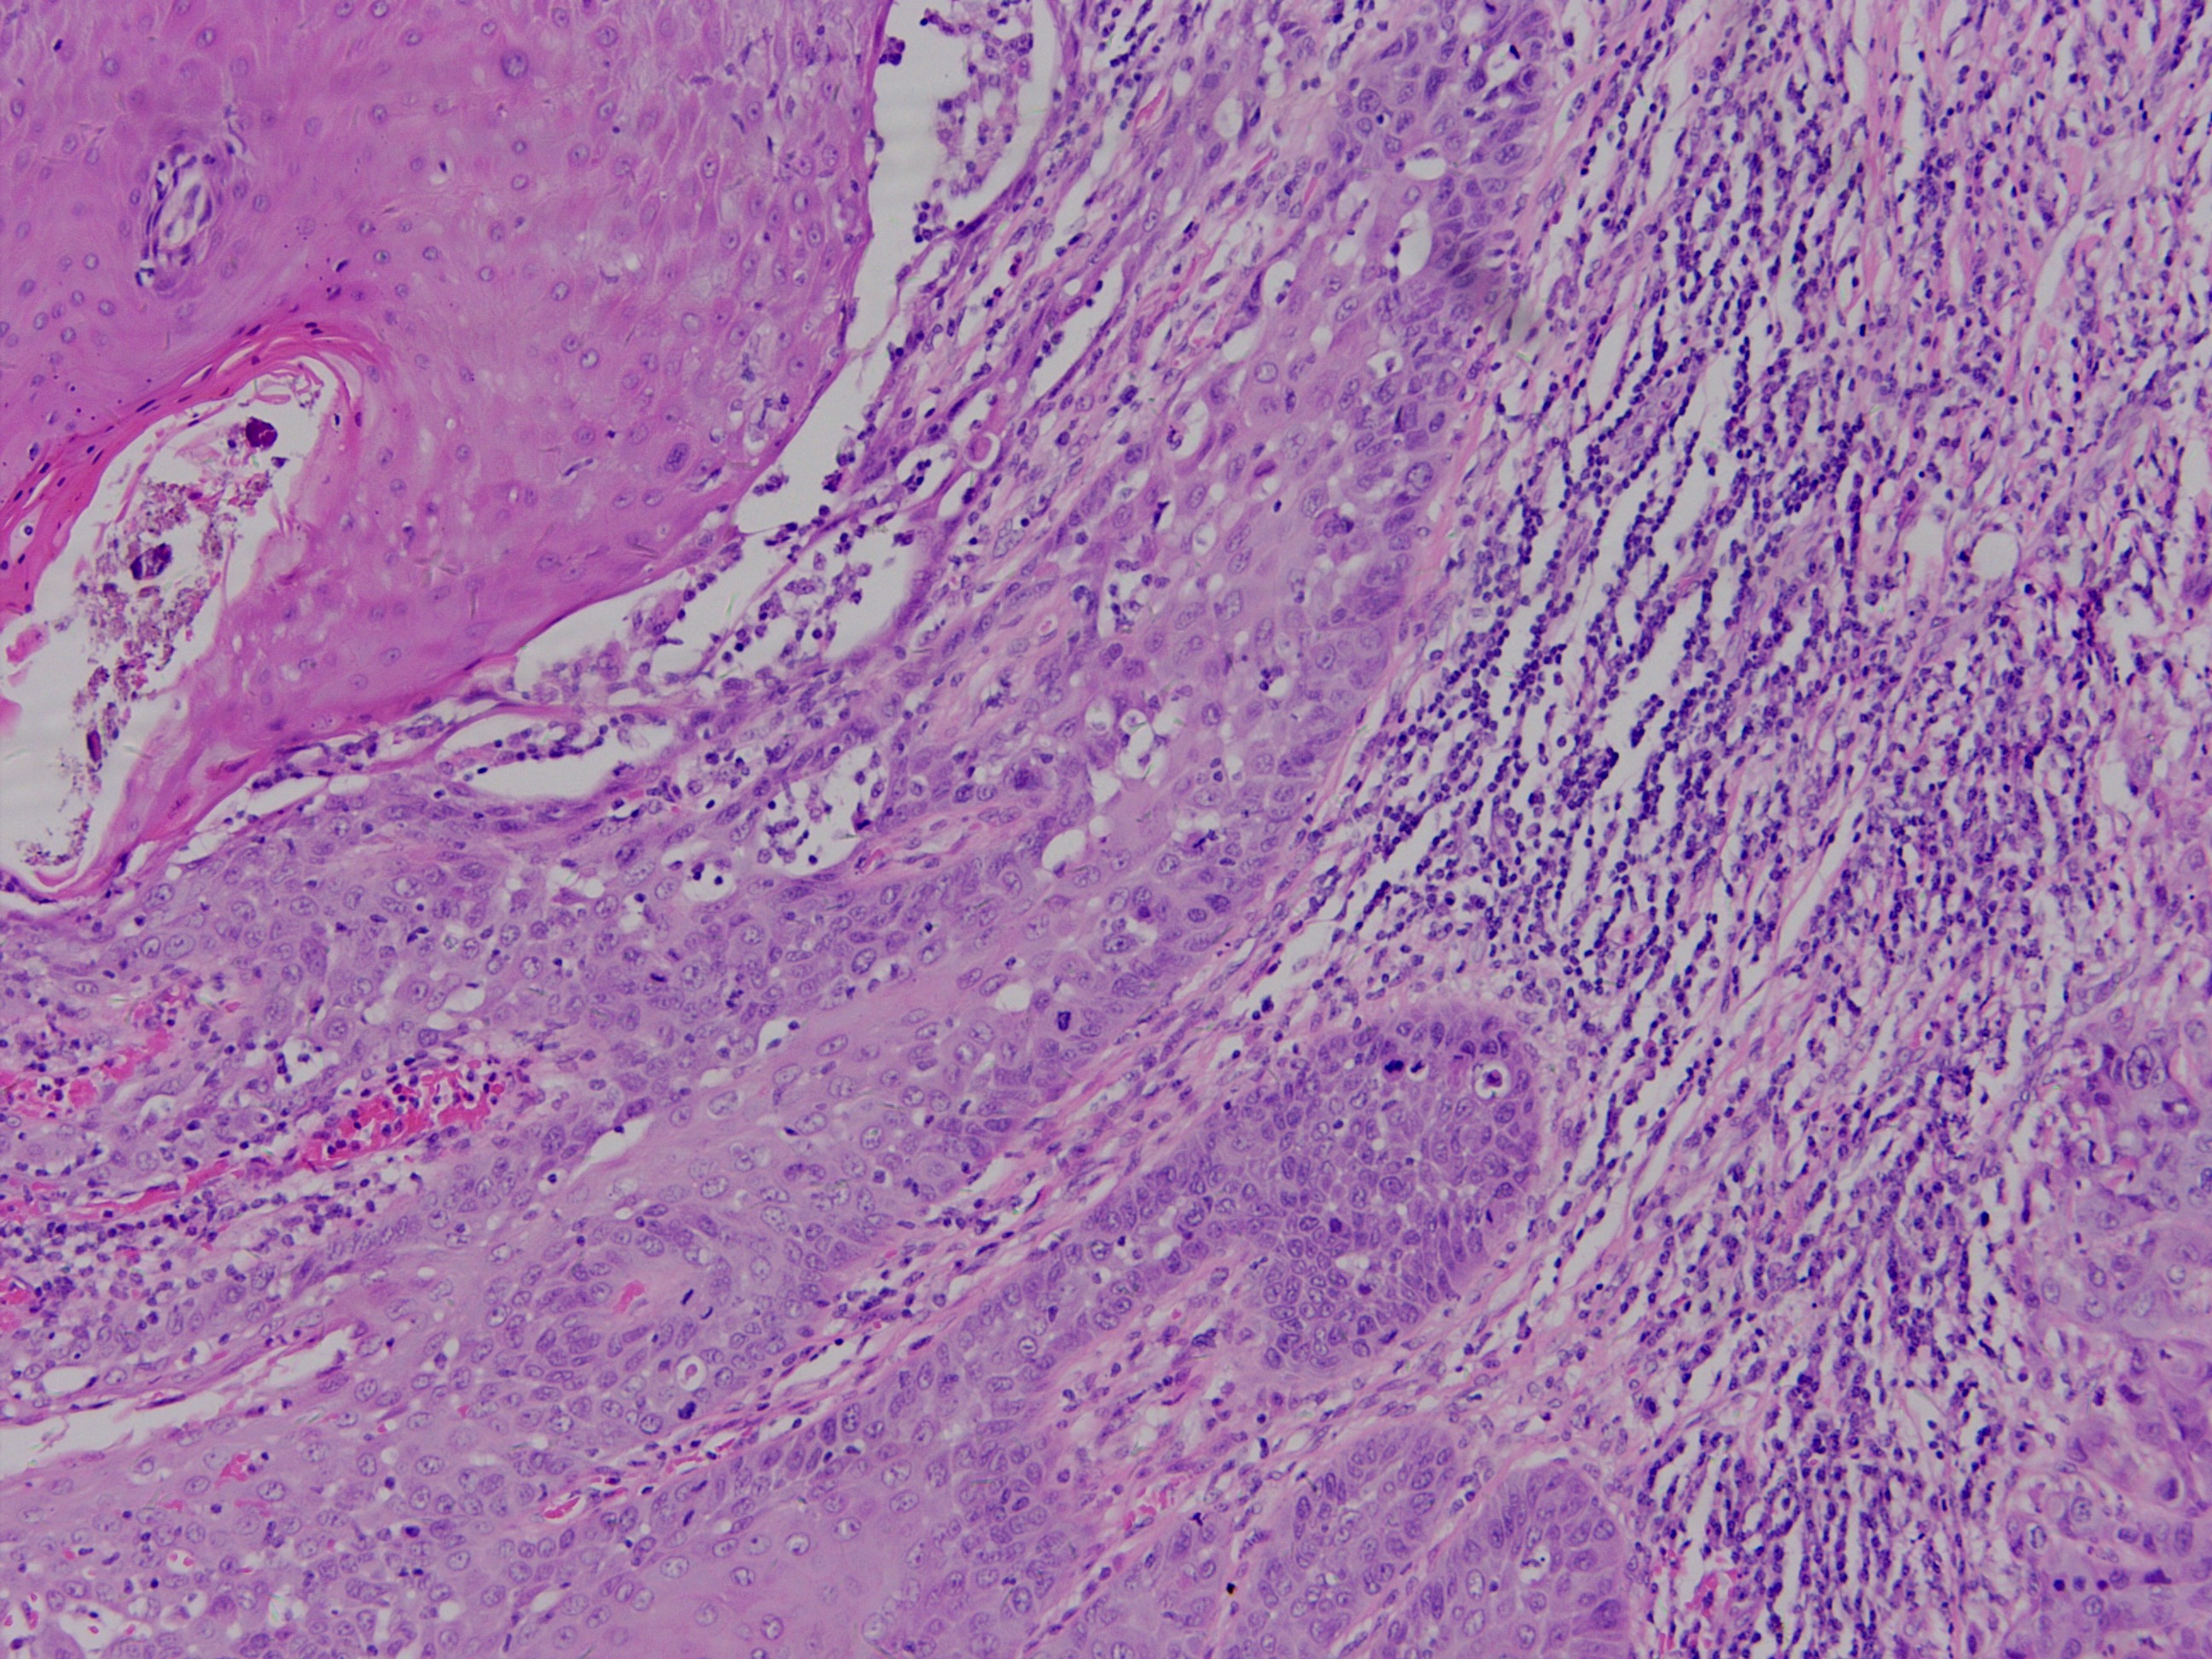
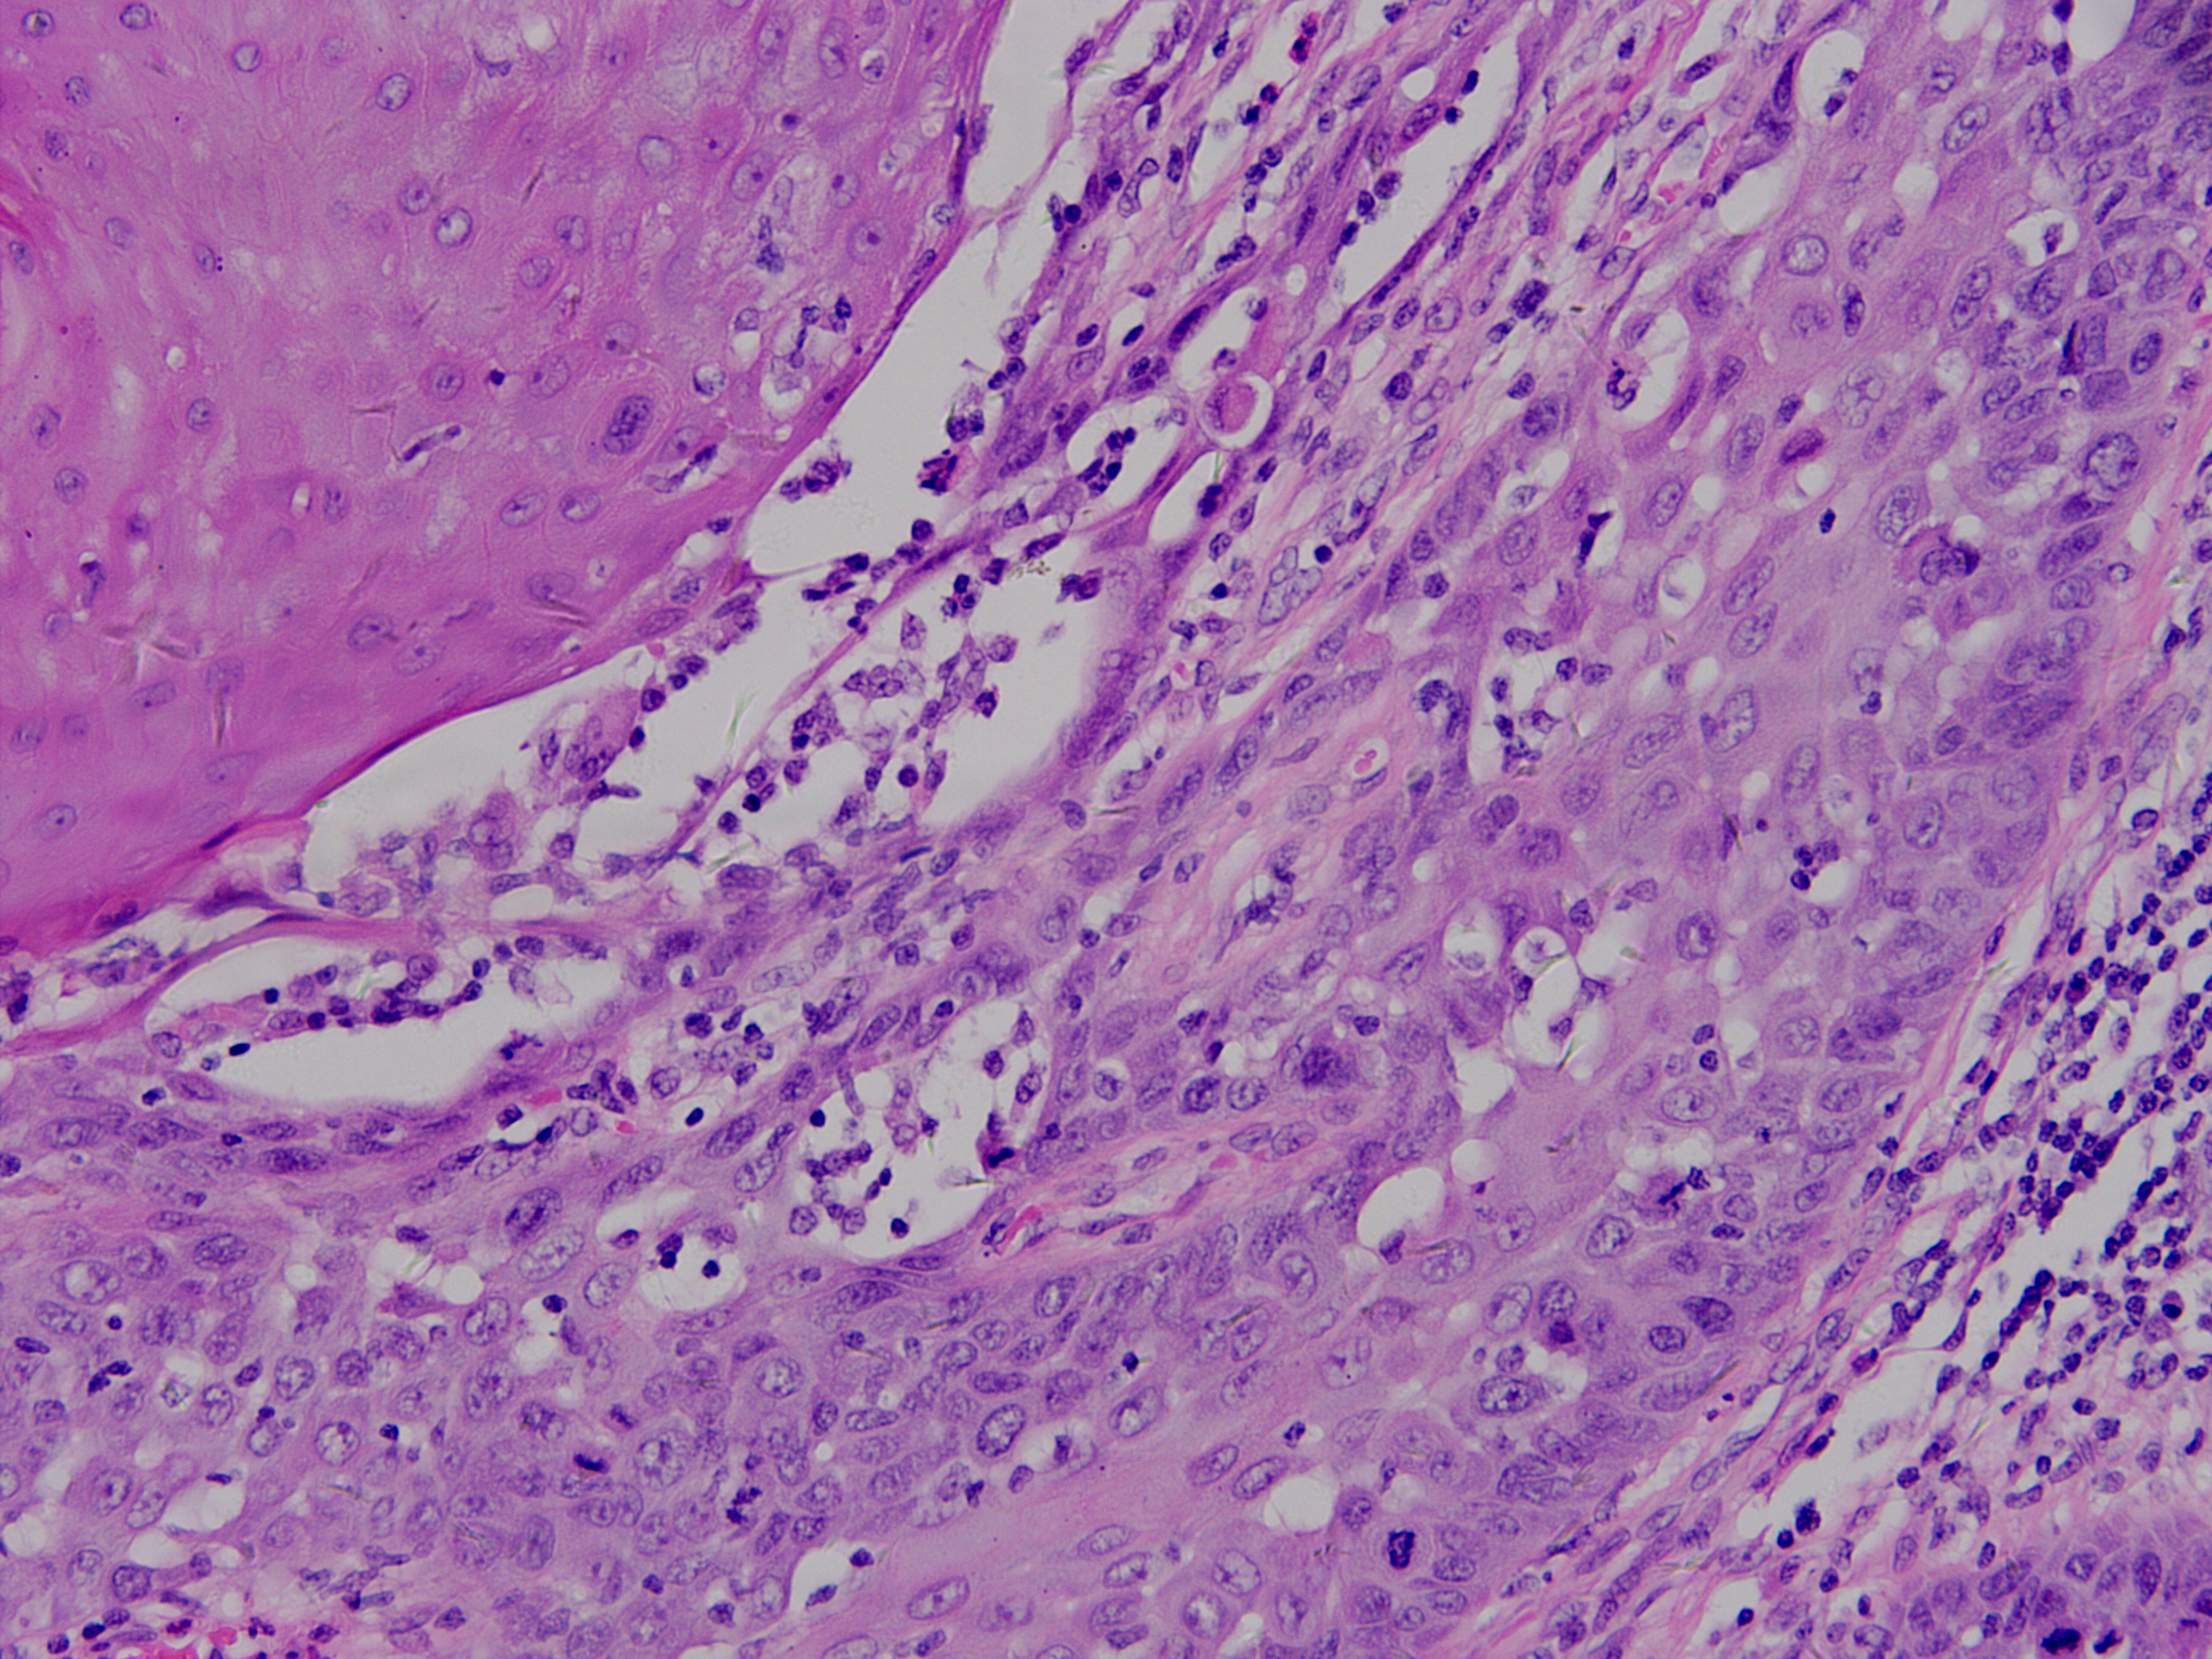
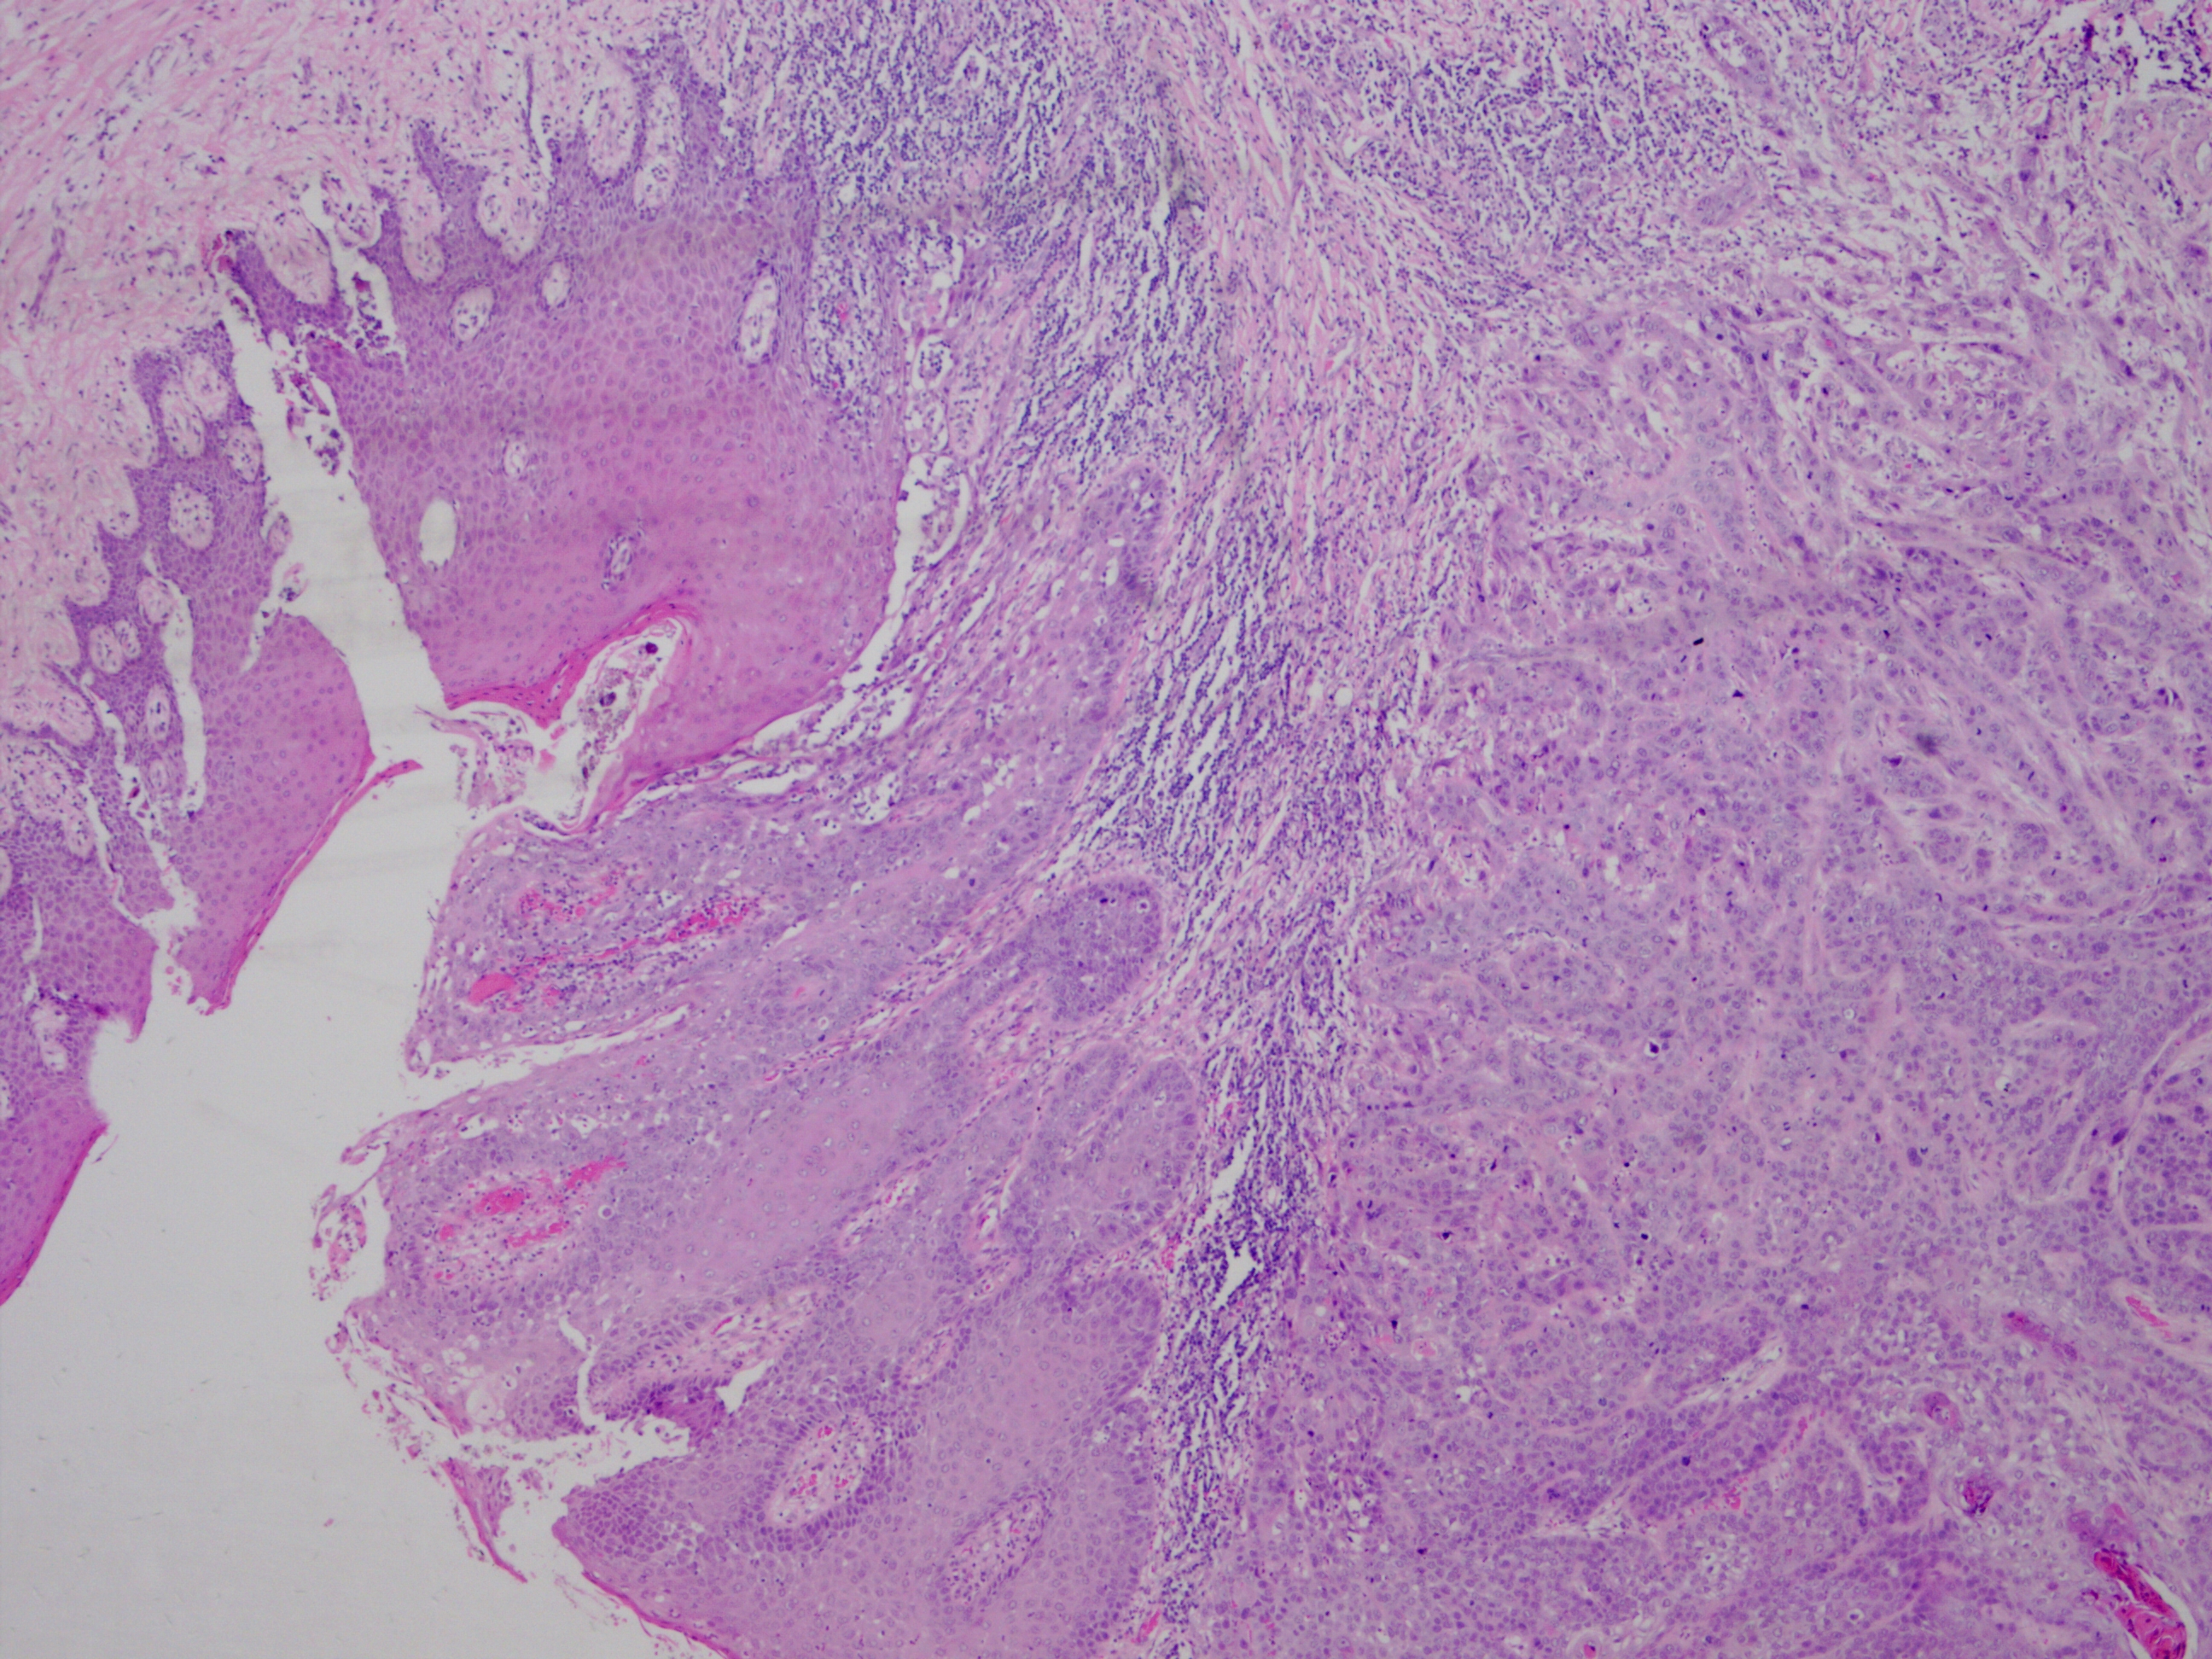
Histology of a lesion of the gingiva or jaw (H&E). The pathologist photographed the lesion at ×100, ×200 and ×40, in that order.
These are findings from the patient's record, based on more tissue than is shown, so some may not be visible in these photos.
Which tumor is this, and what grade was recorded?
Squamous cell carcinoma (SCC), moderately differentiated.
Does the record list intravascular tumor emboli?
No.
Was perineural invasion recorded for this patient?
No.
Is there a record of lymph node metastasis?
No, none was recorded.
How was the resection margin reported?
Negative.